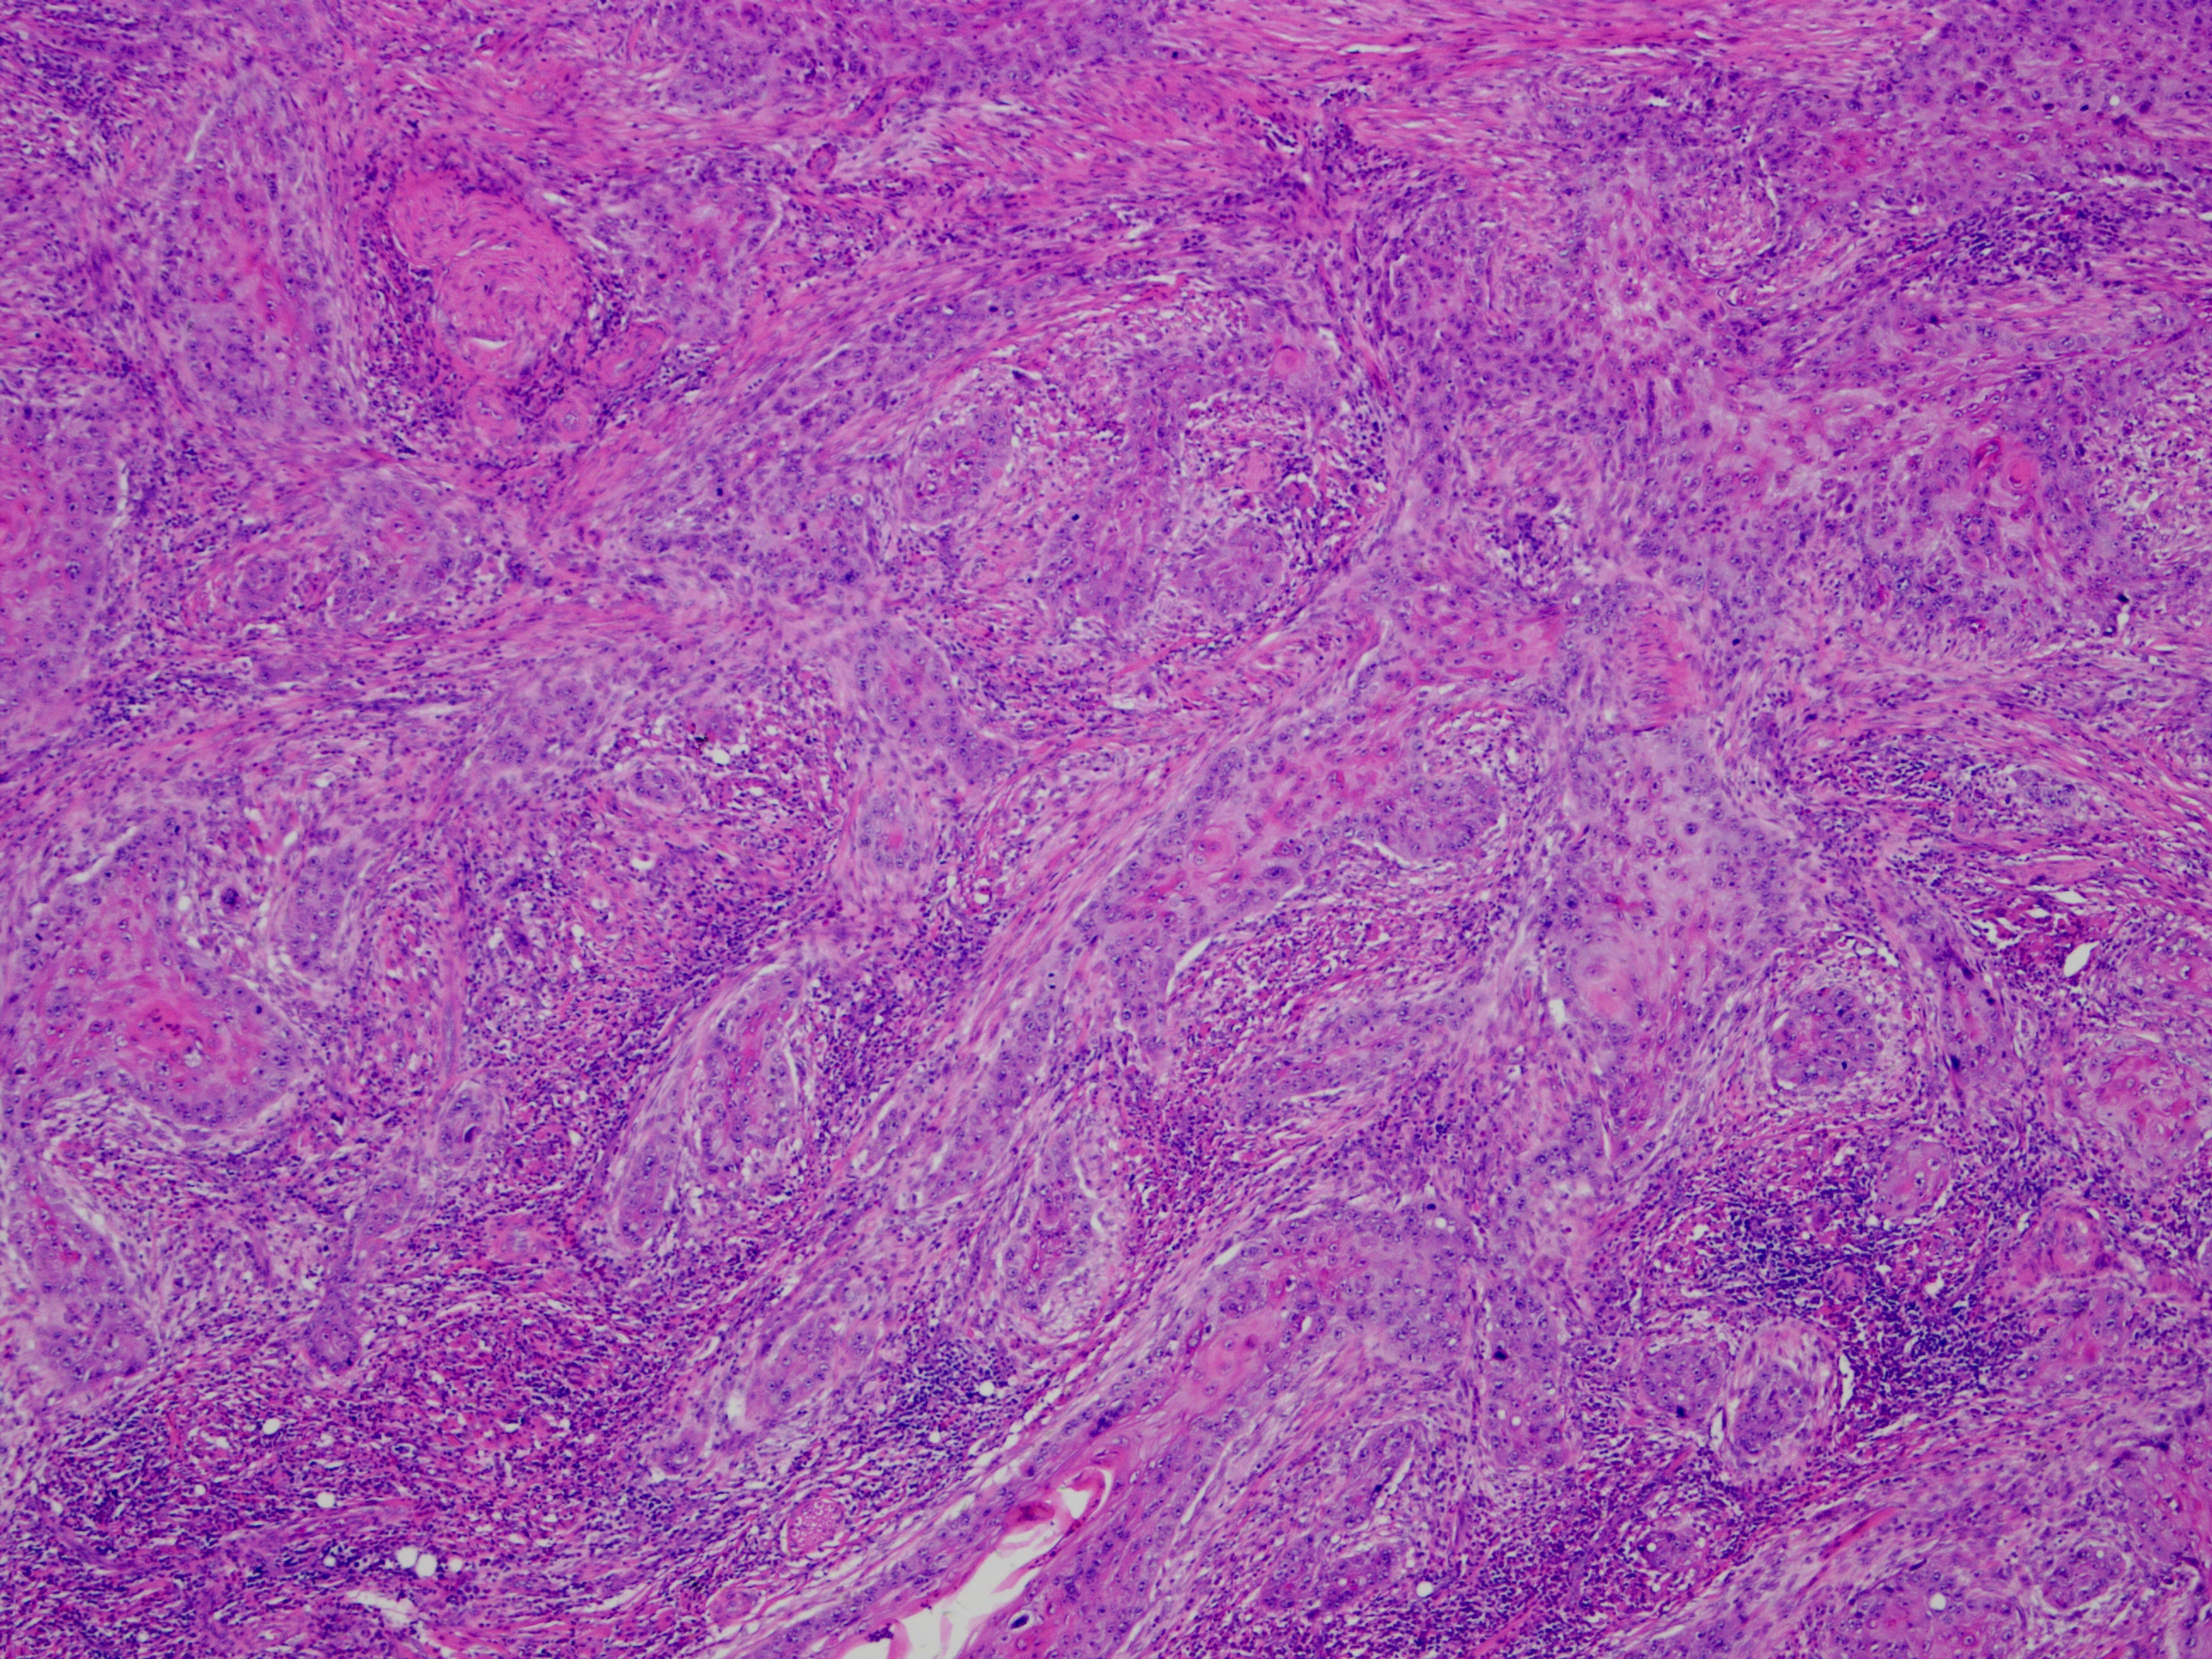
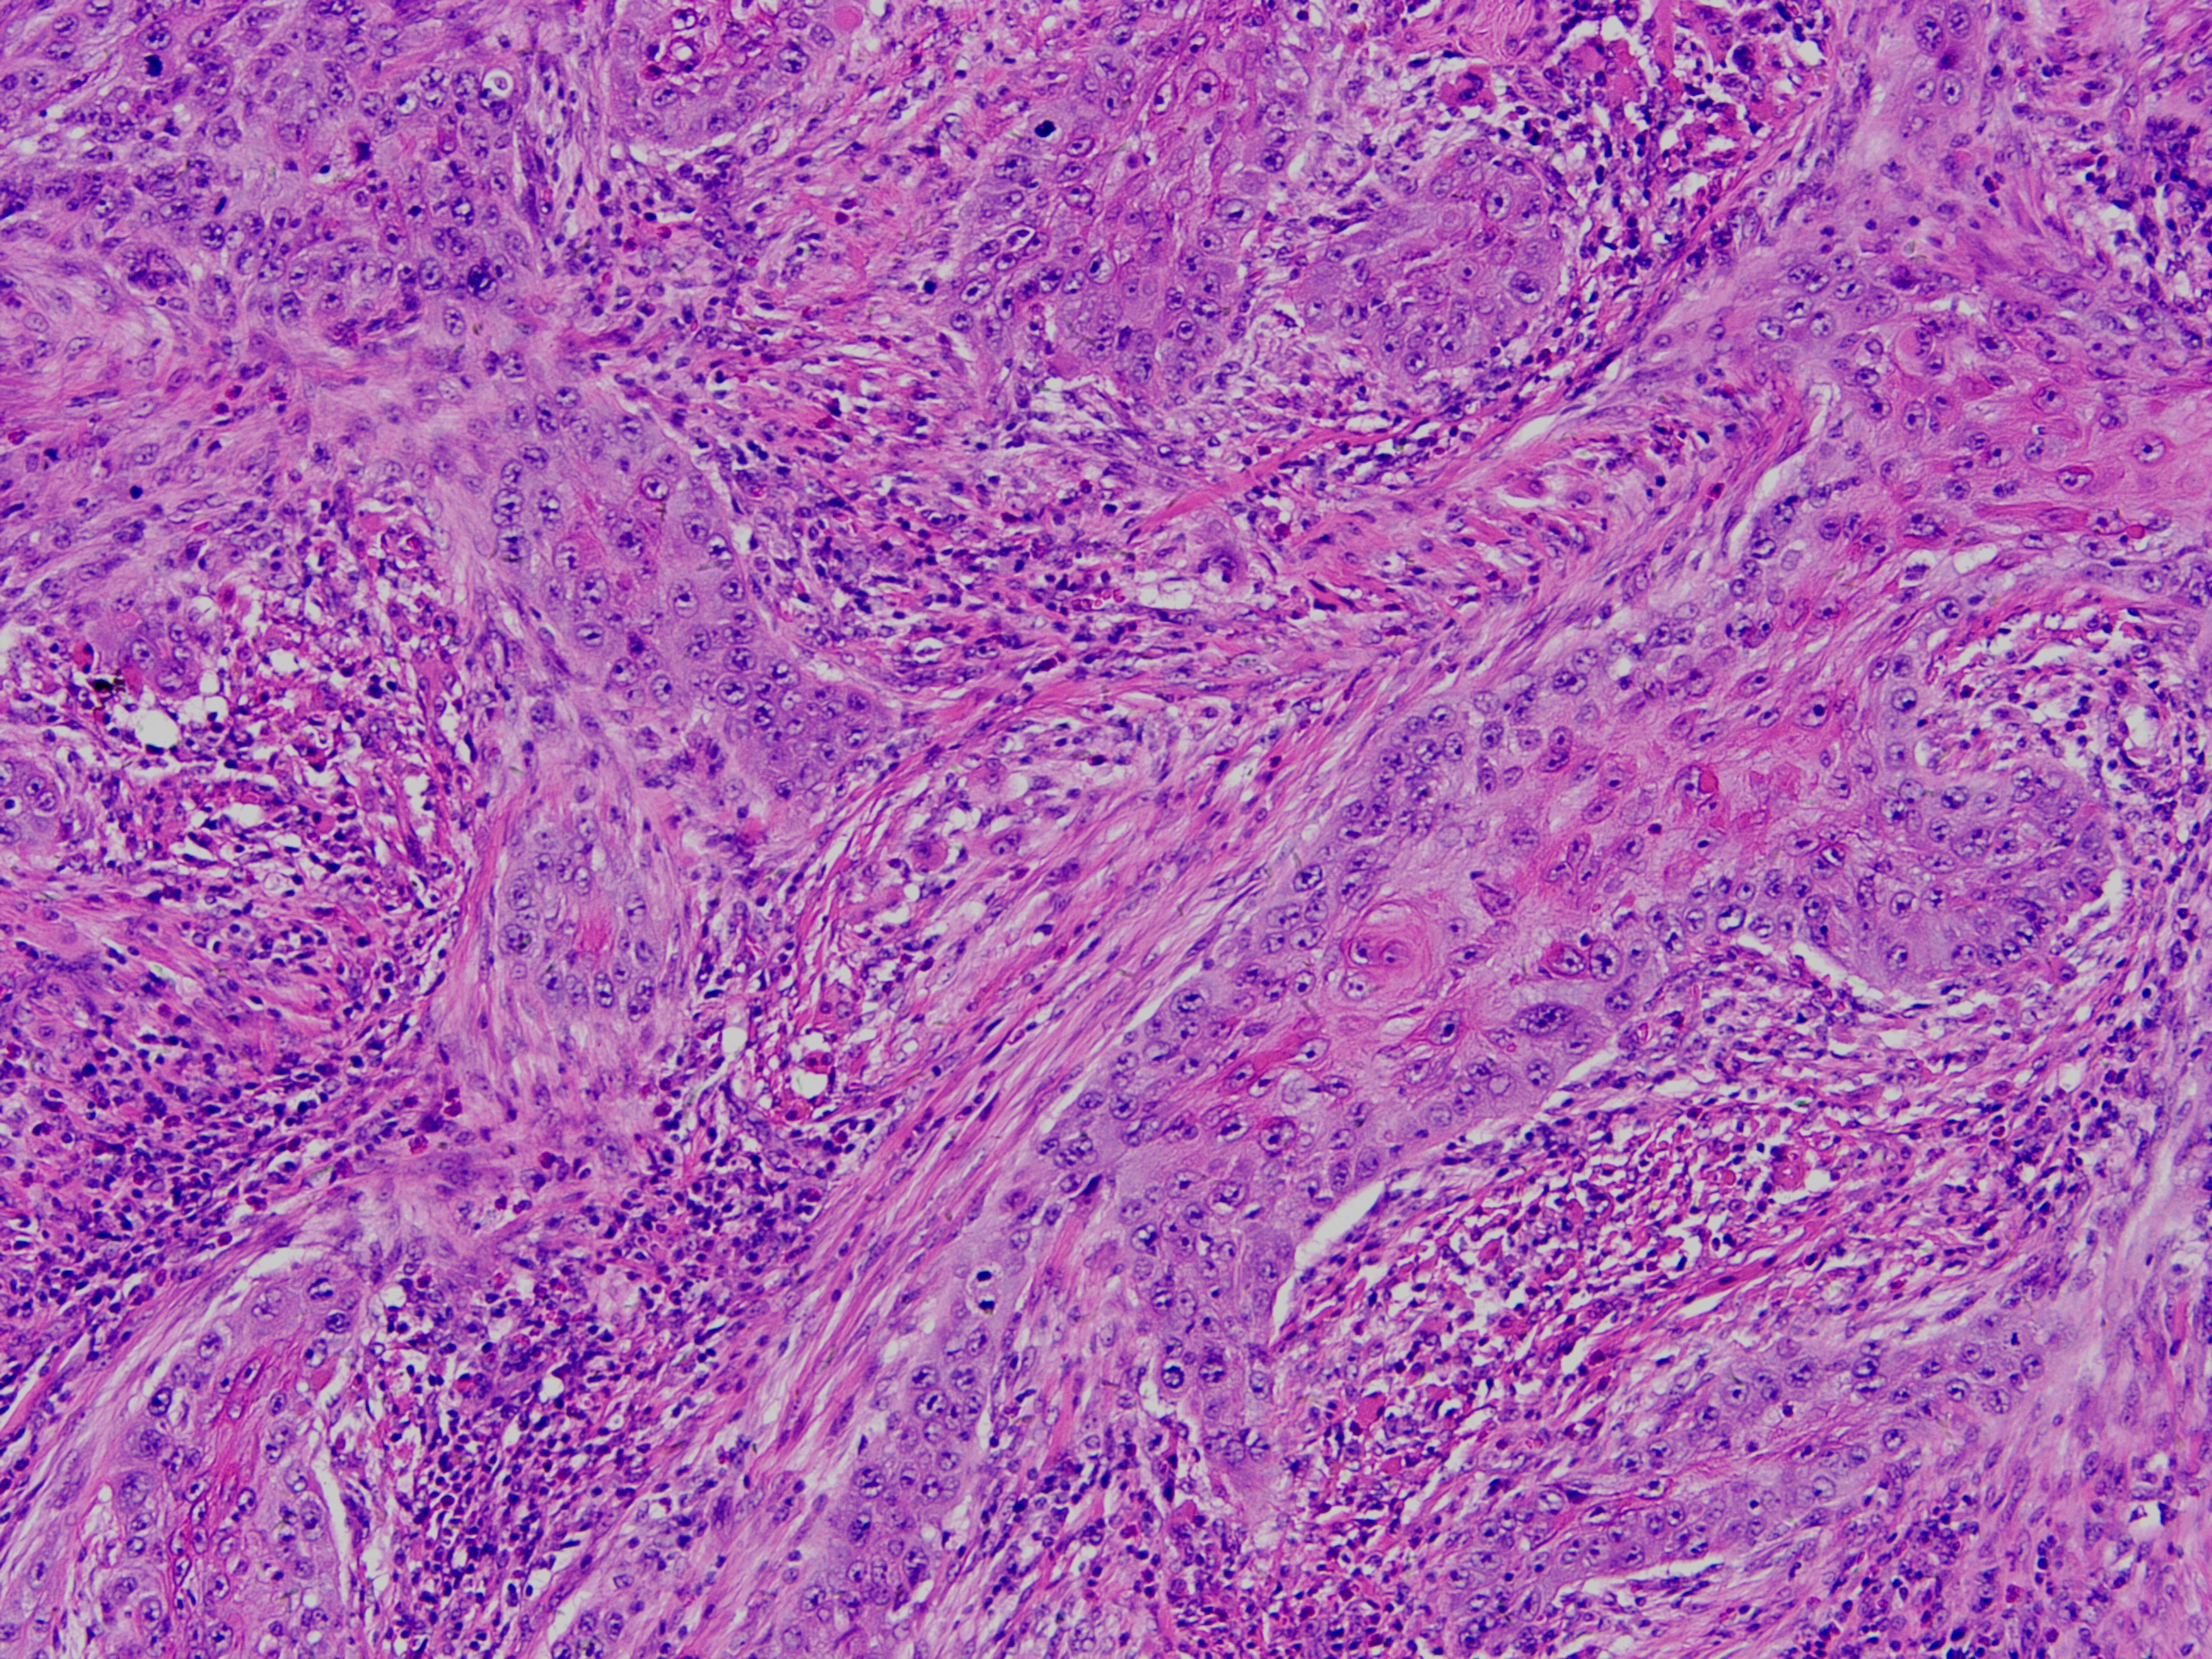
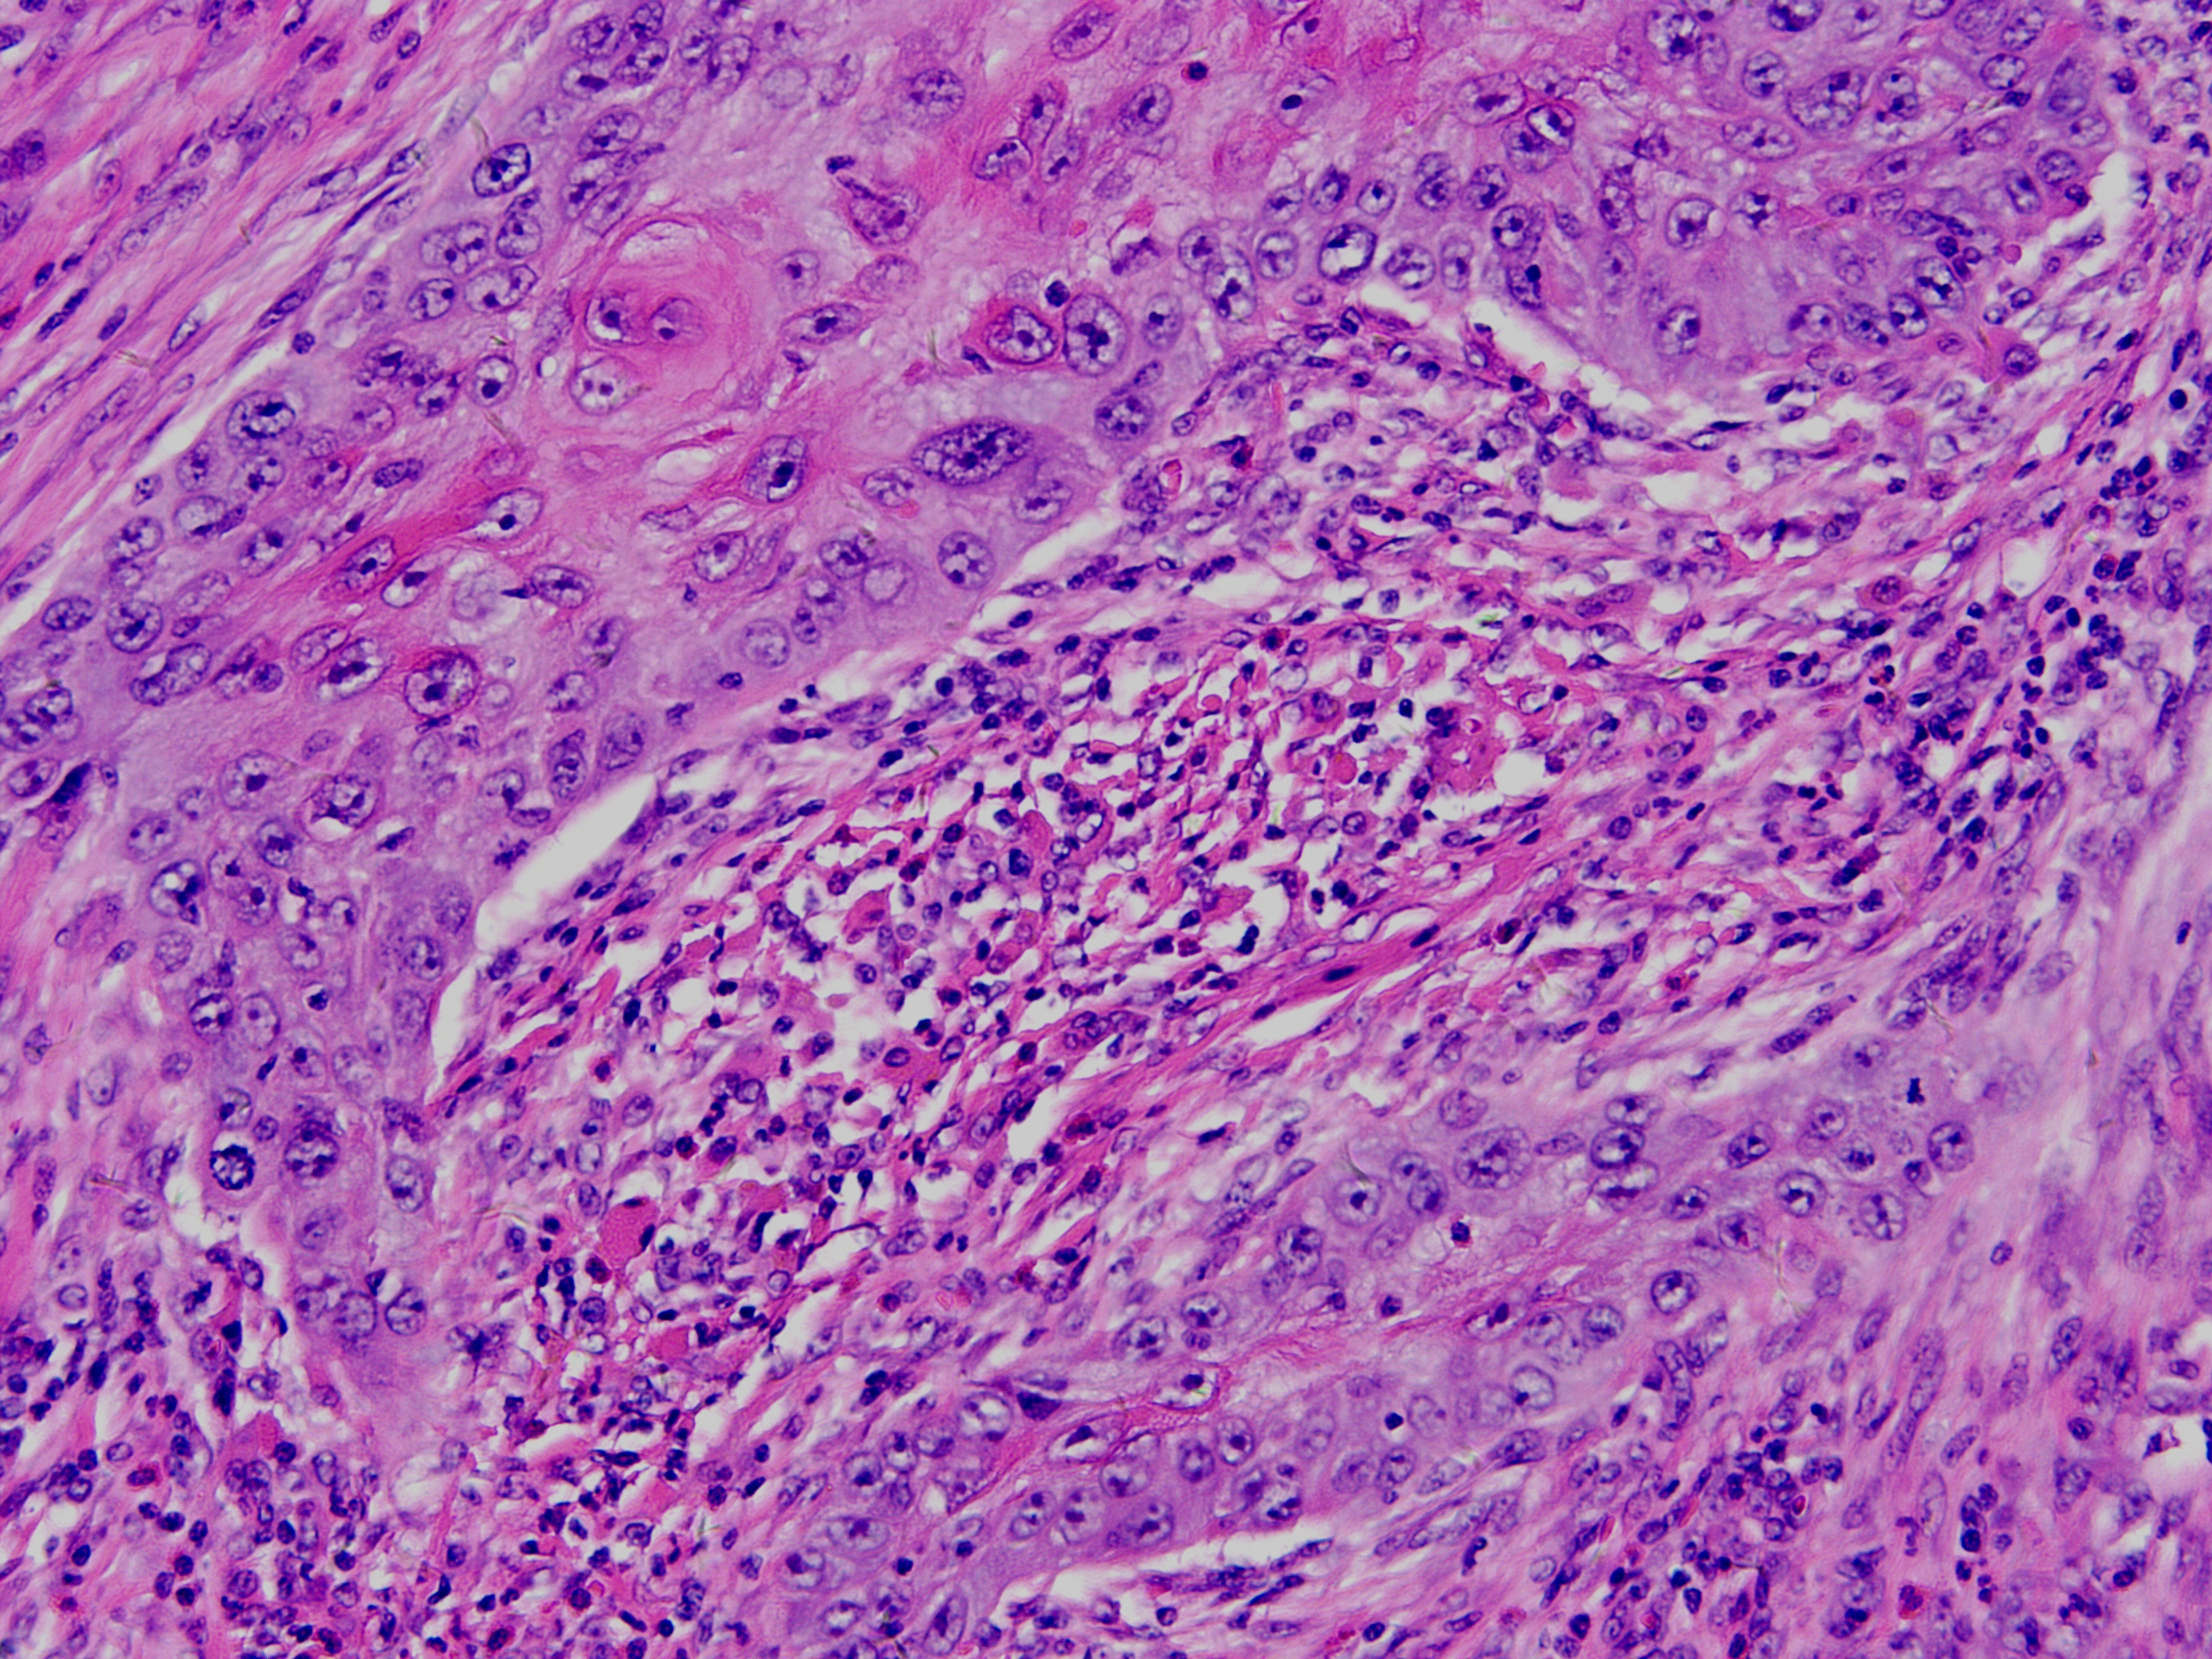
Hematoxylin and eosin section from the tongue, with the central part of the tumor photographed through the microscope using 4x, 10x and 20x objectives, in that order.
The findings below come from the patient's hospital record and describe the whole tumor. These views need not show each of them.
The recorded diagnosis is squamous cell carcinoma, moderately differentiated. The record shows no intravascular tumor emboli, perineural invasion (PNI) or metastasis to head and neck lymph nodes. The resection margin was negative.